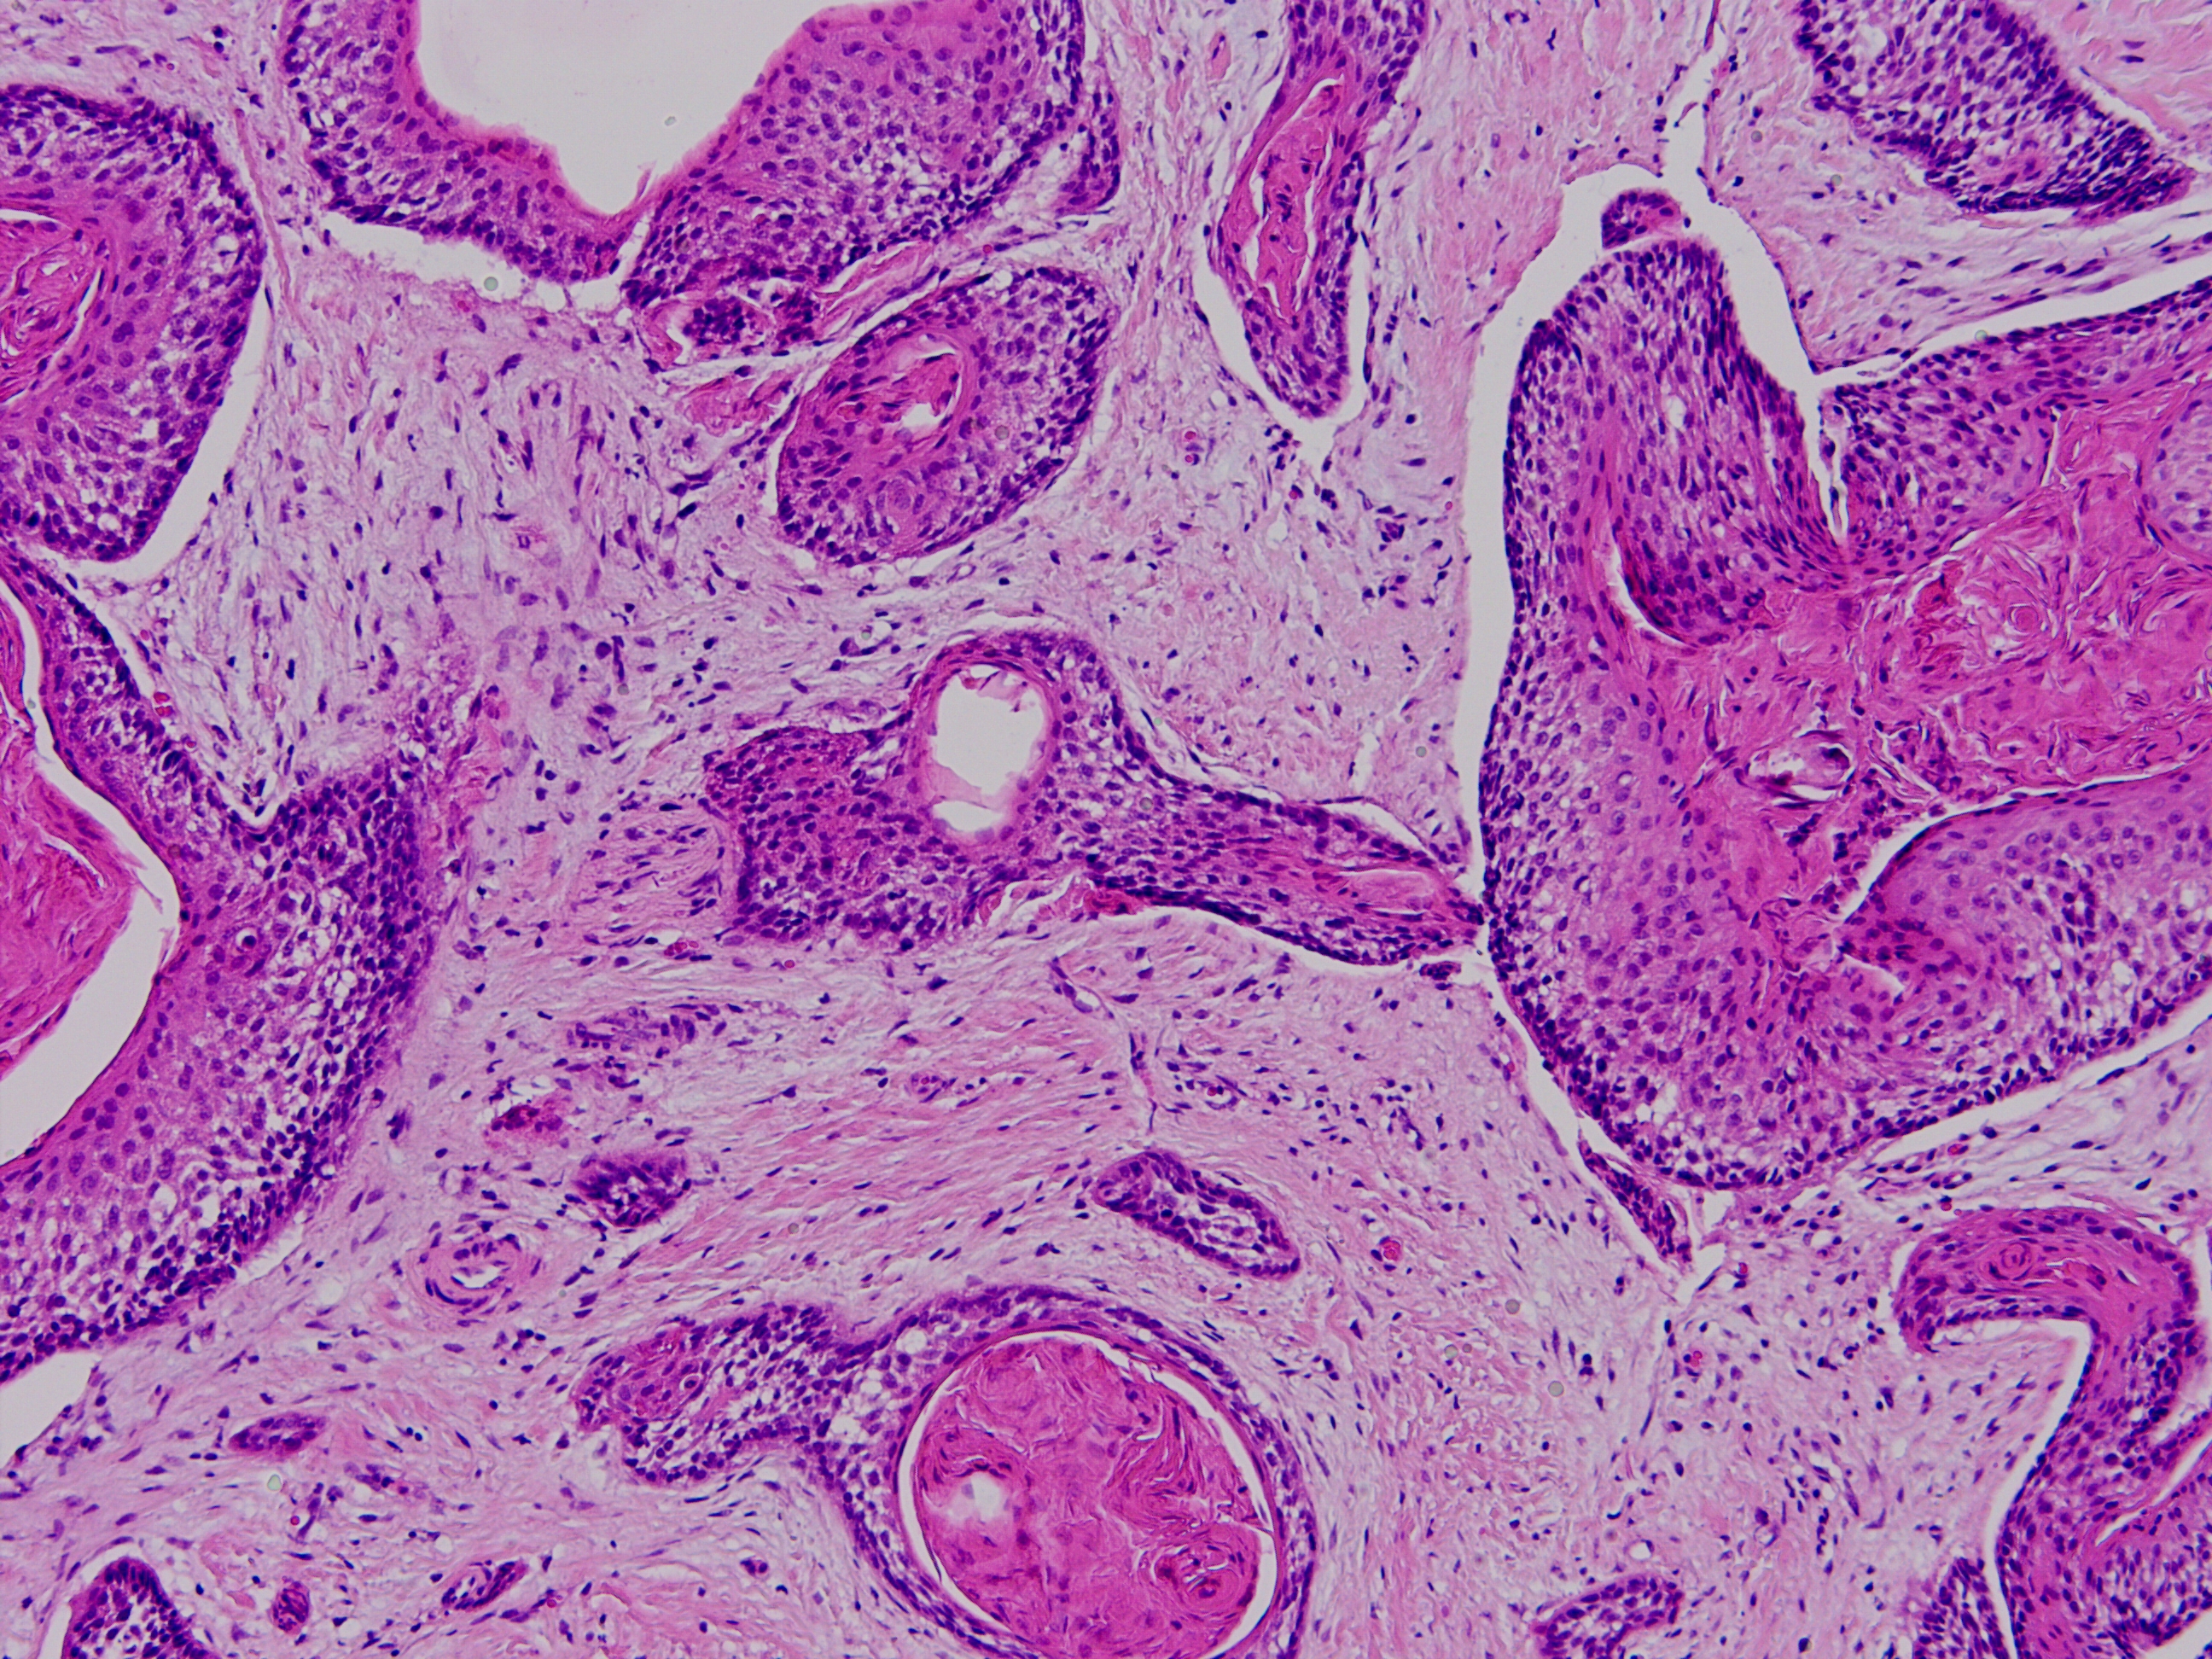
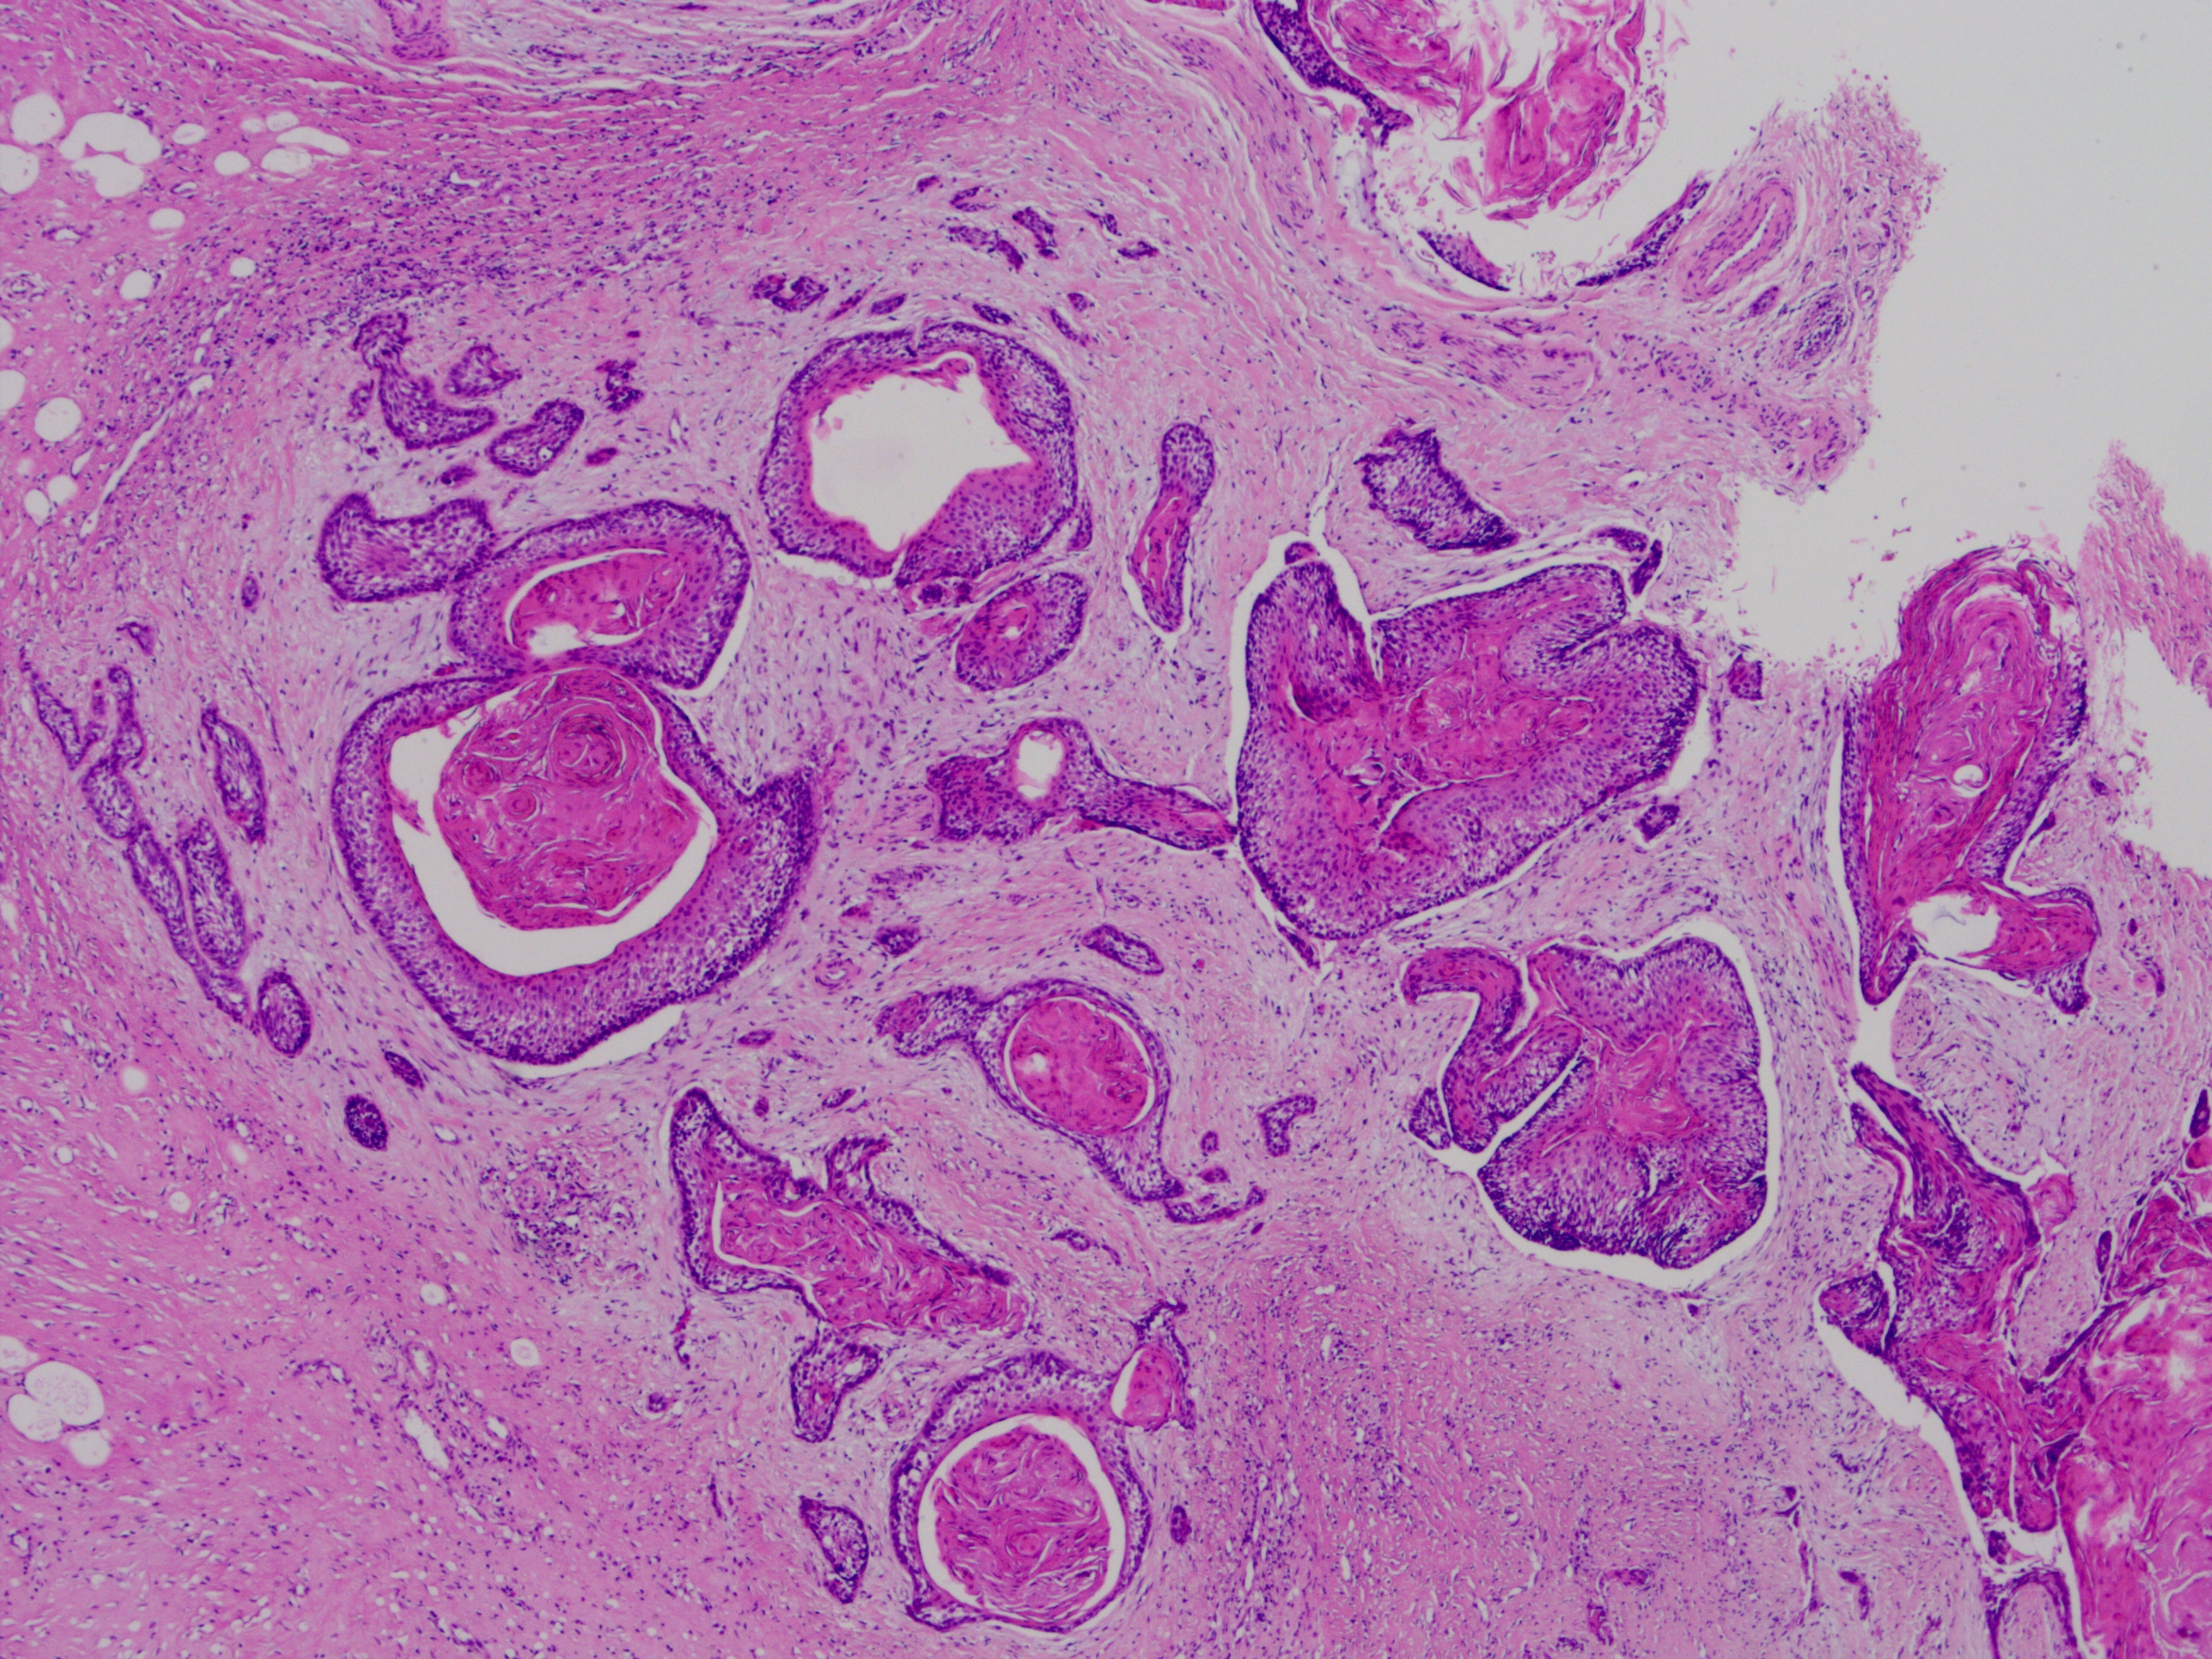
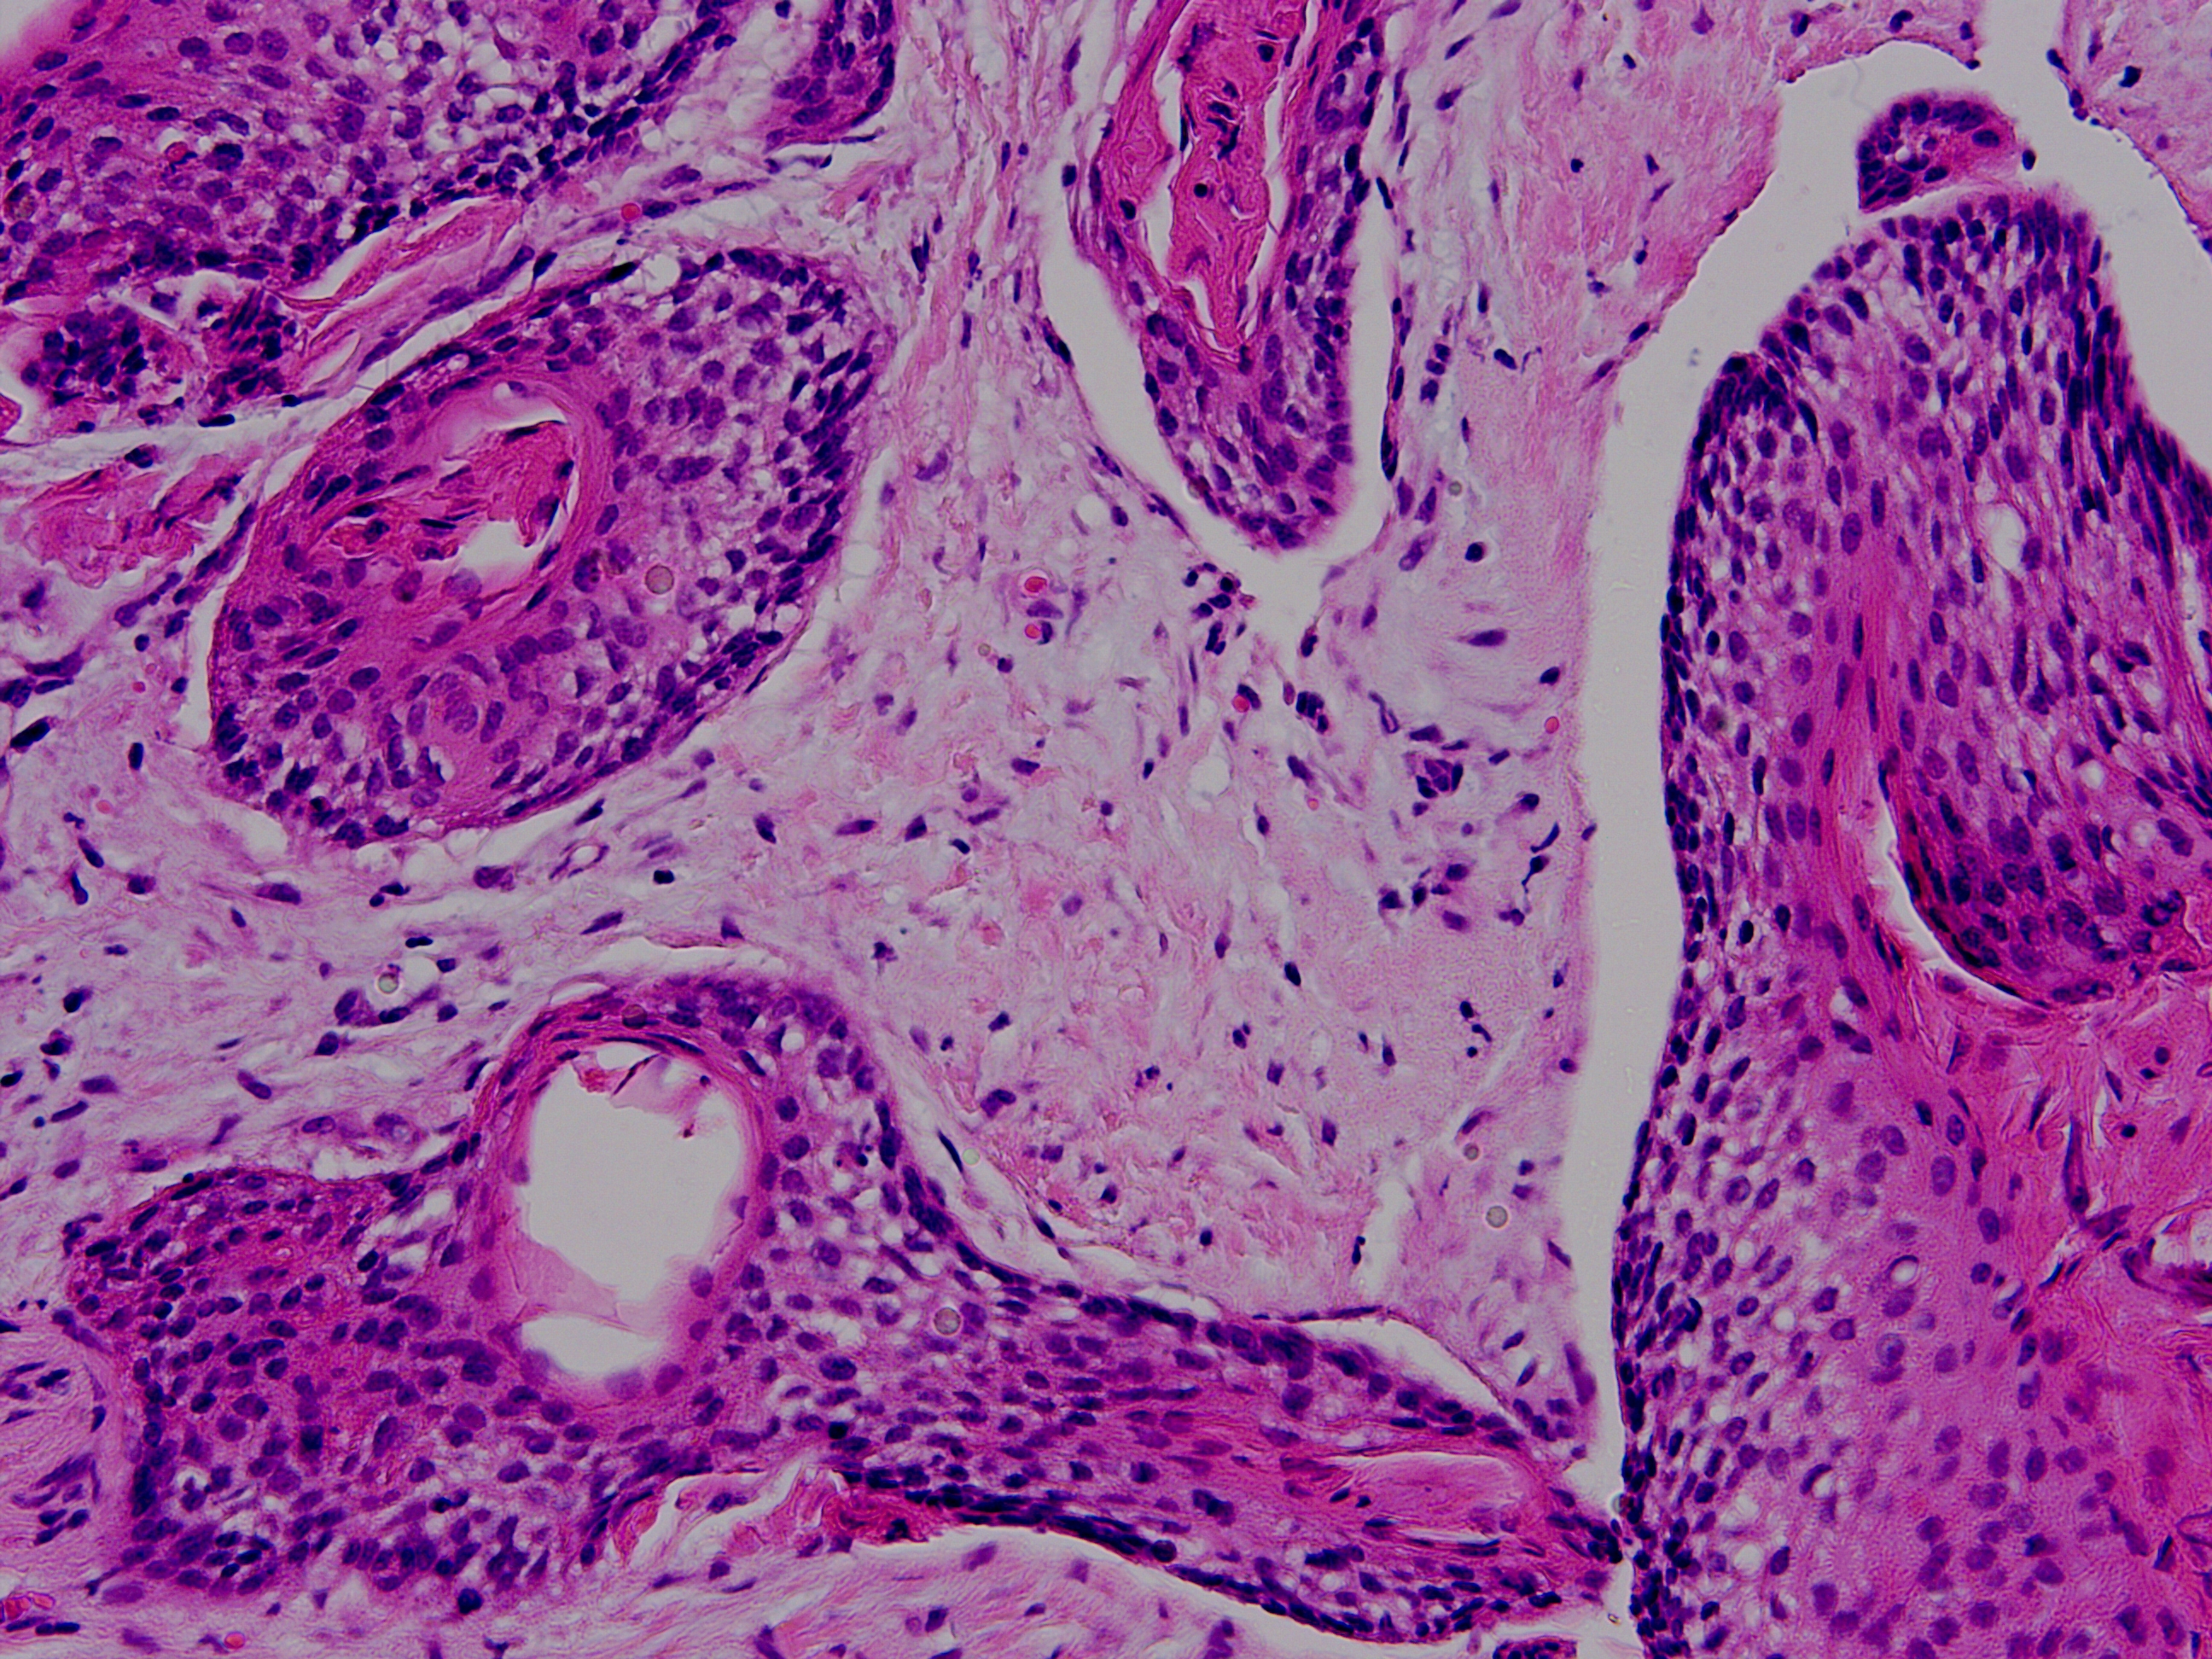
Three views of one area using 10x, 4x and 20x objectives, in that order: a lesion removed from the tongue, stained with H&E, showing the central part of the tumor.
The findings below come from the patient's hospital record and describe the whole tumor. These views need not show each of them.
{"diagnosis": "squamous cell carcinoma", "differentiation": "moderately differentiated", "recorded_in_chart": {"vascular_invasion": false, "perineural_invasion": false, "lymph_node_metastasis": false, "surgical_margin": "negative"}}